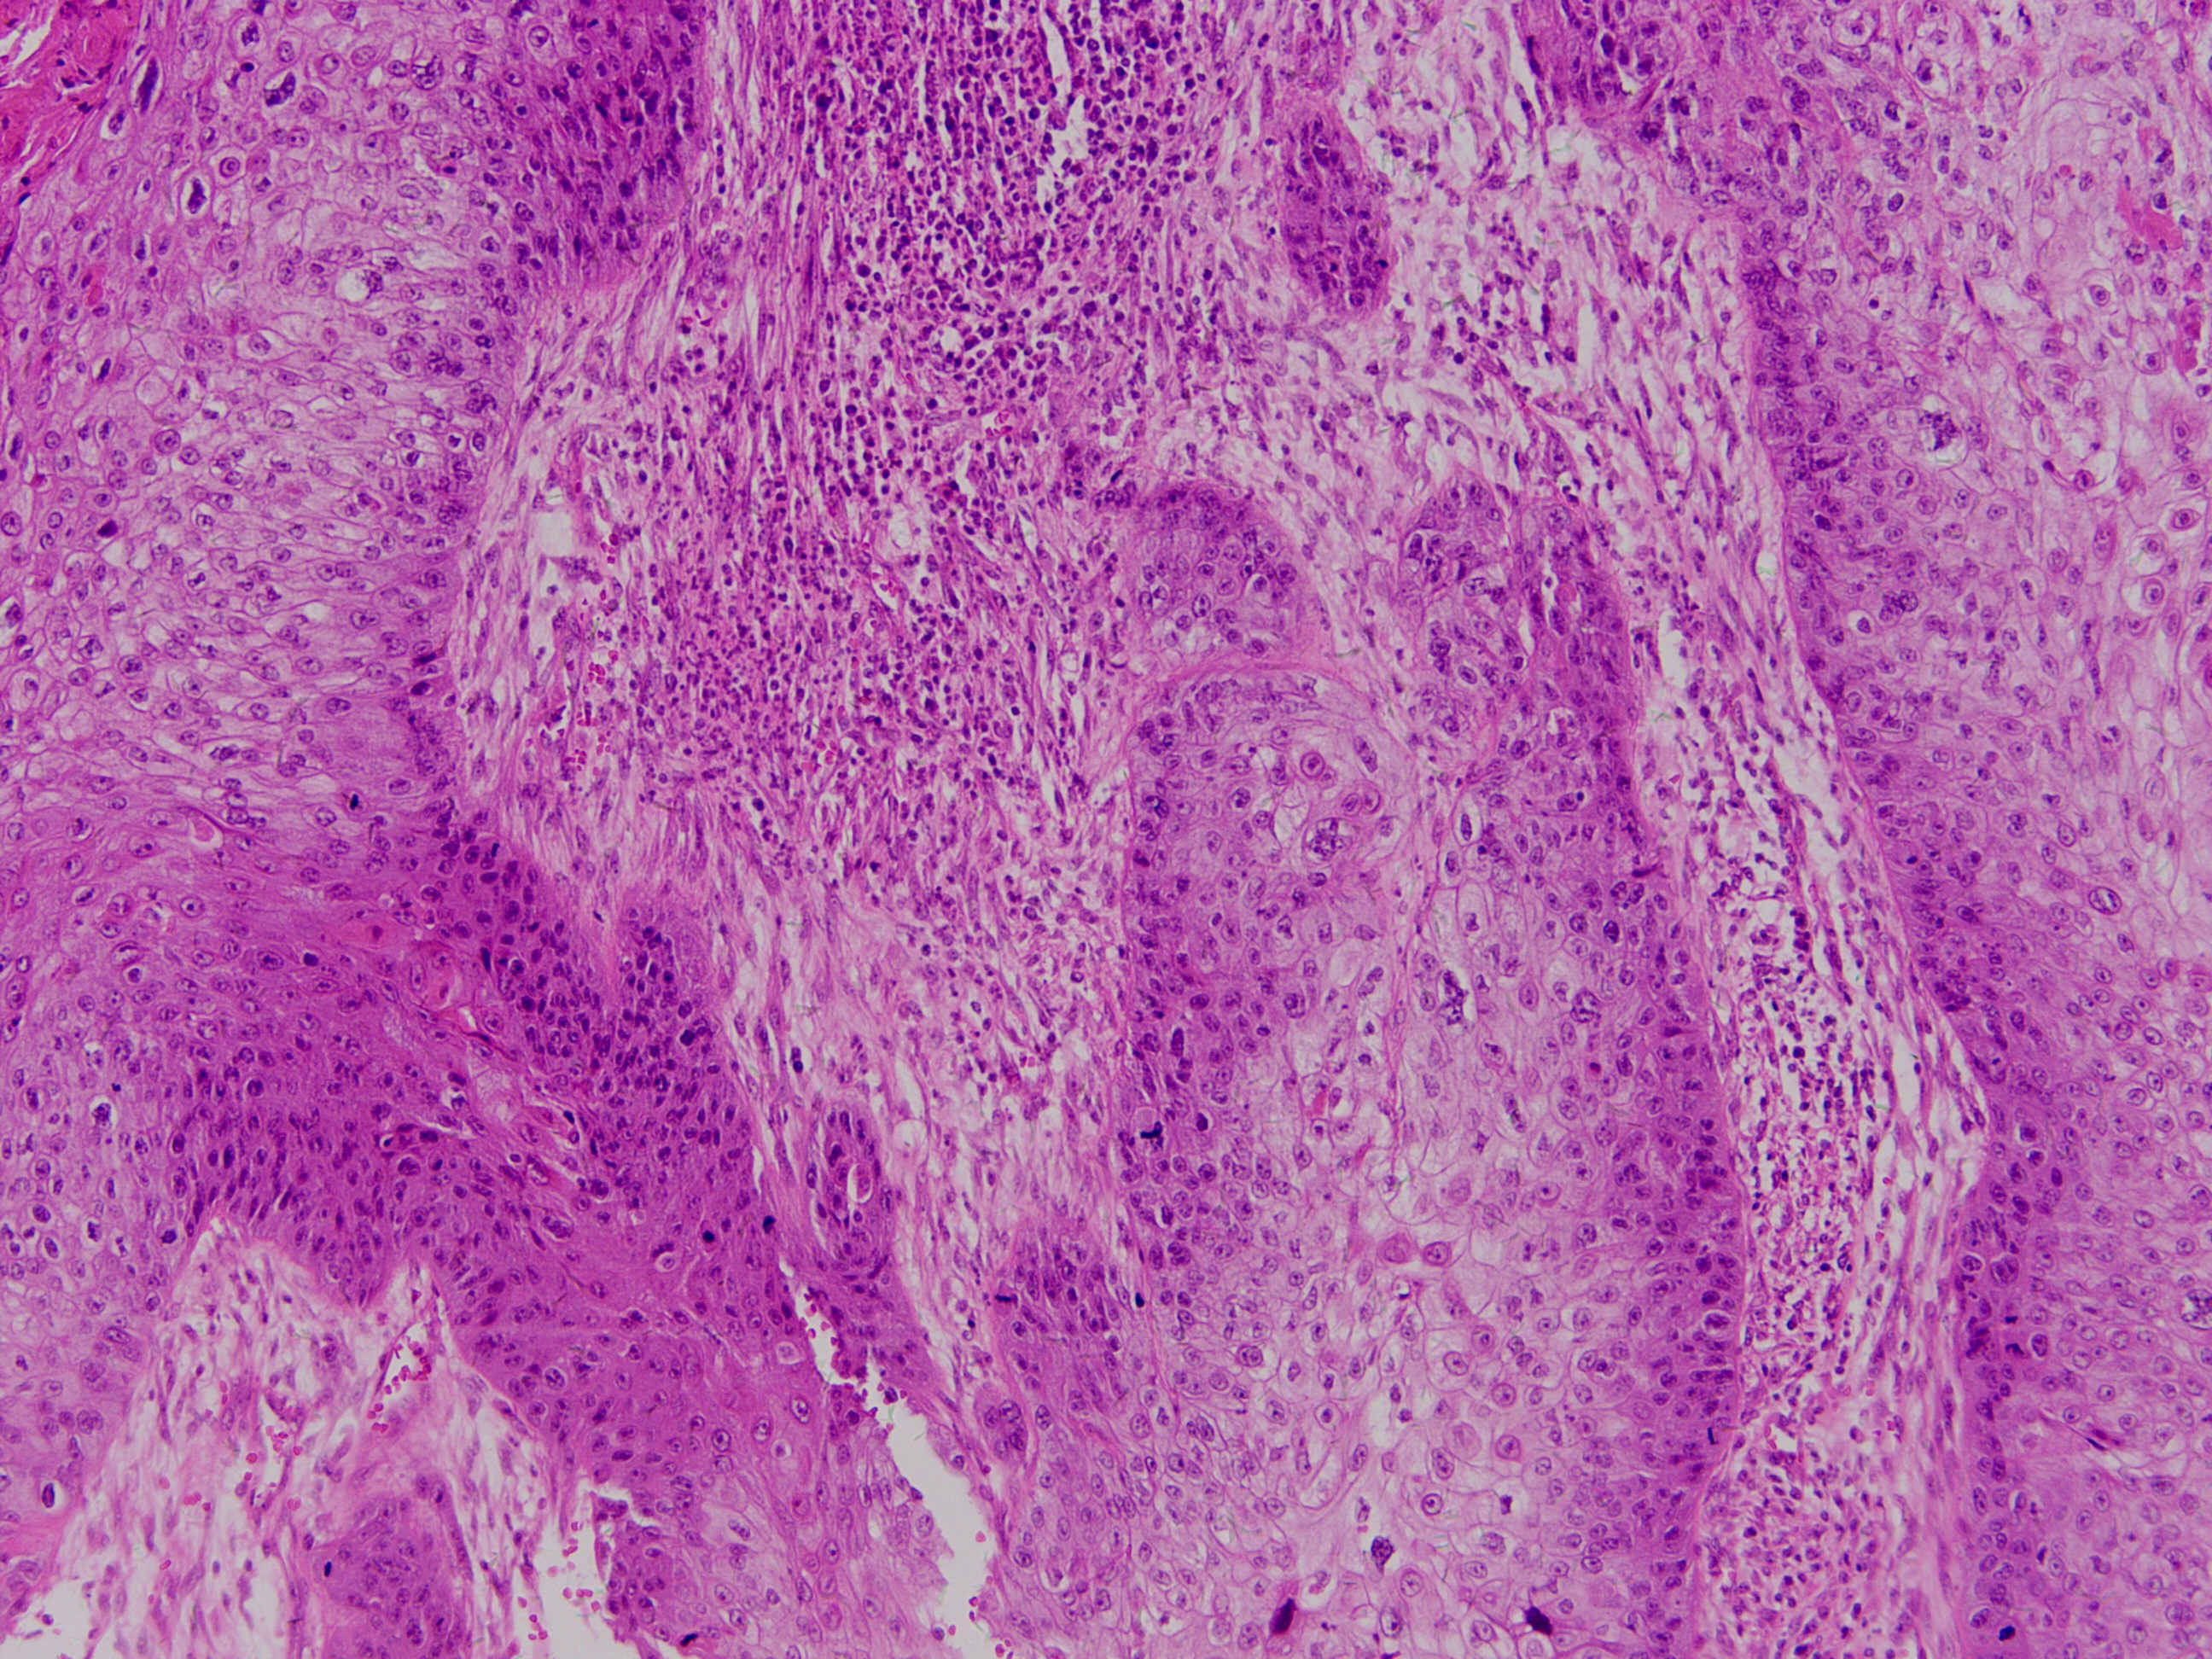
Above: ×100.
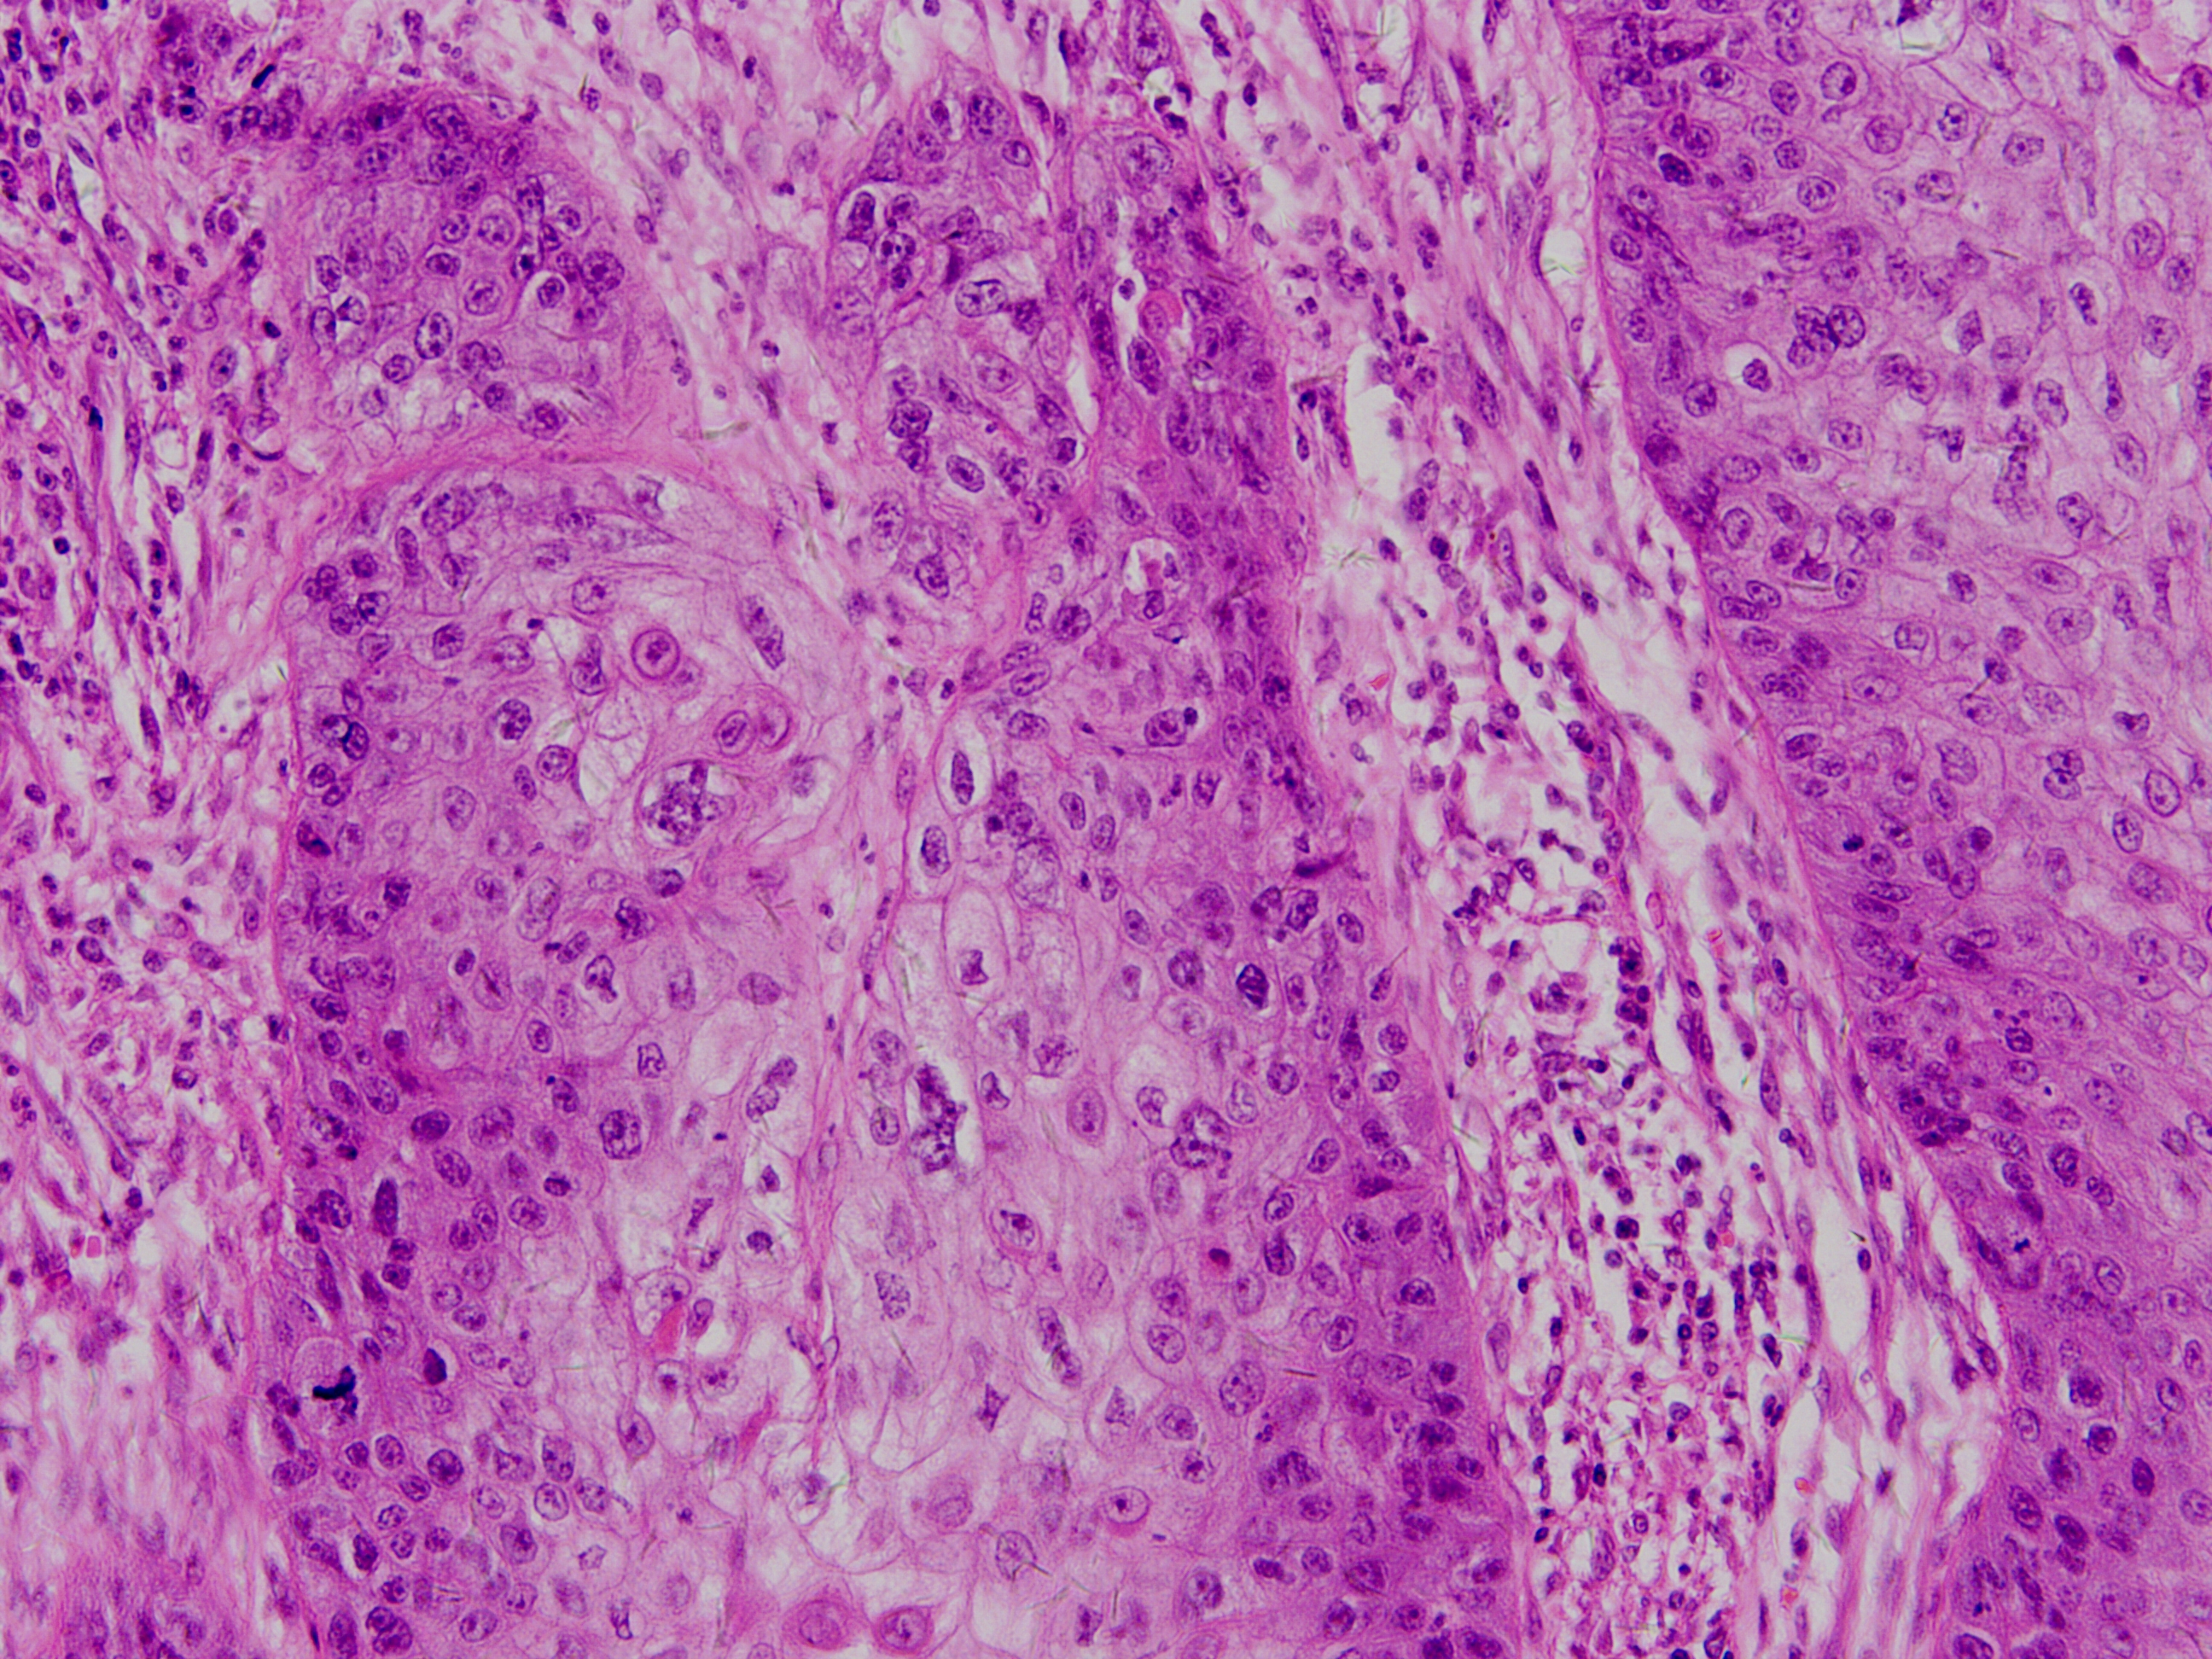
Above: ×200.
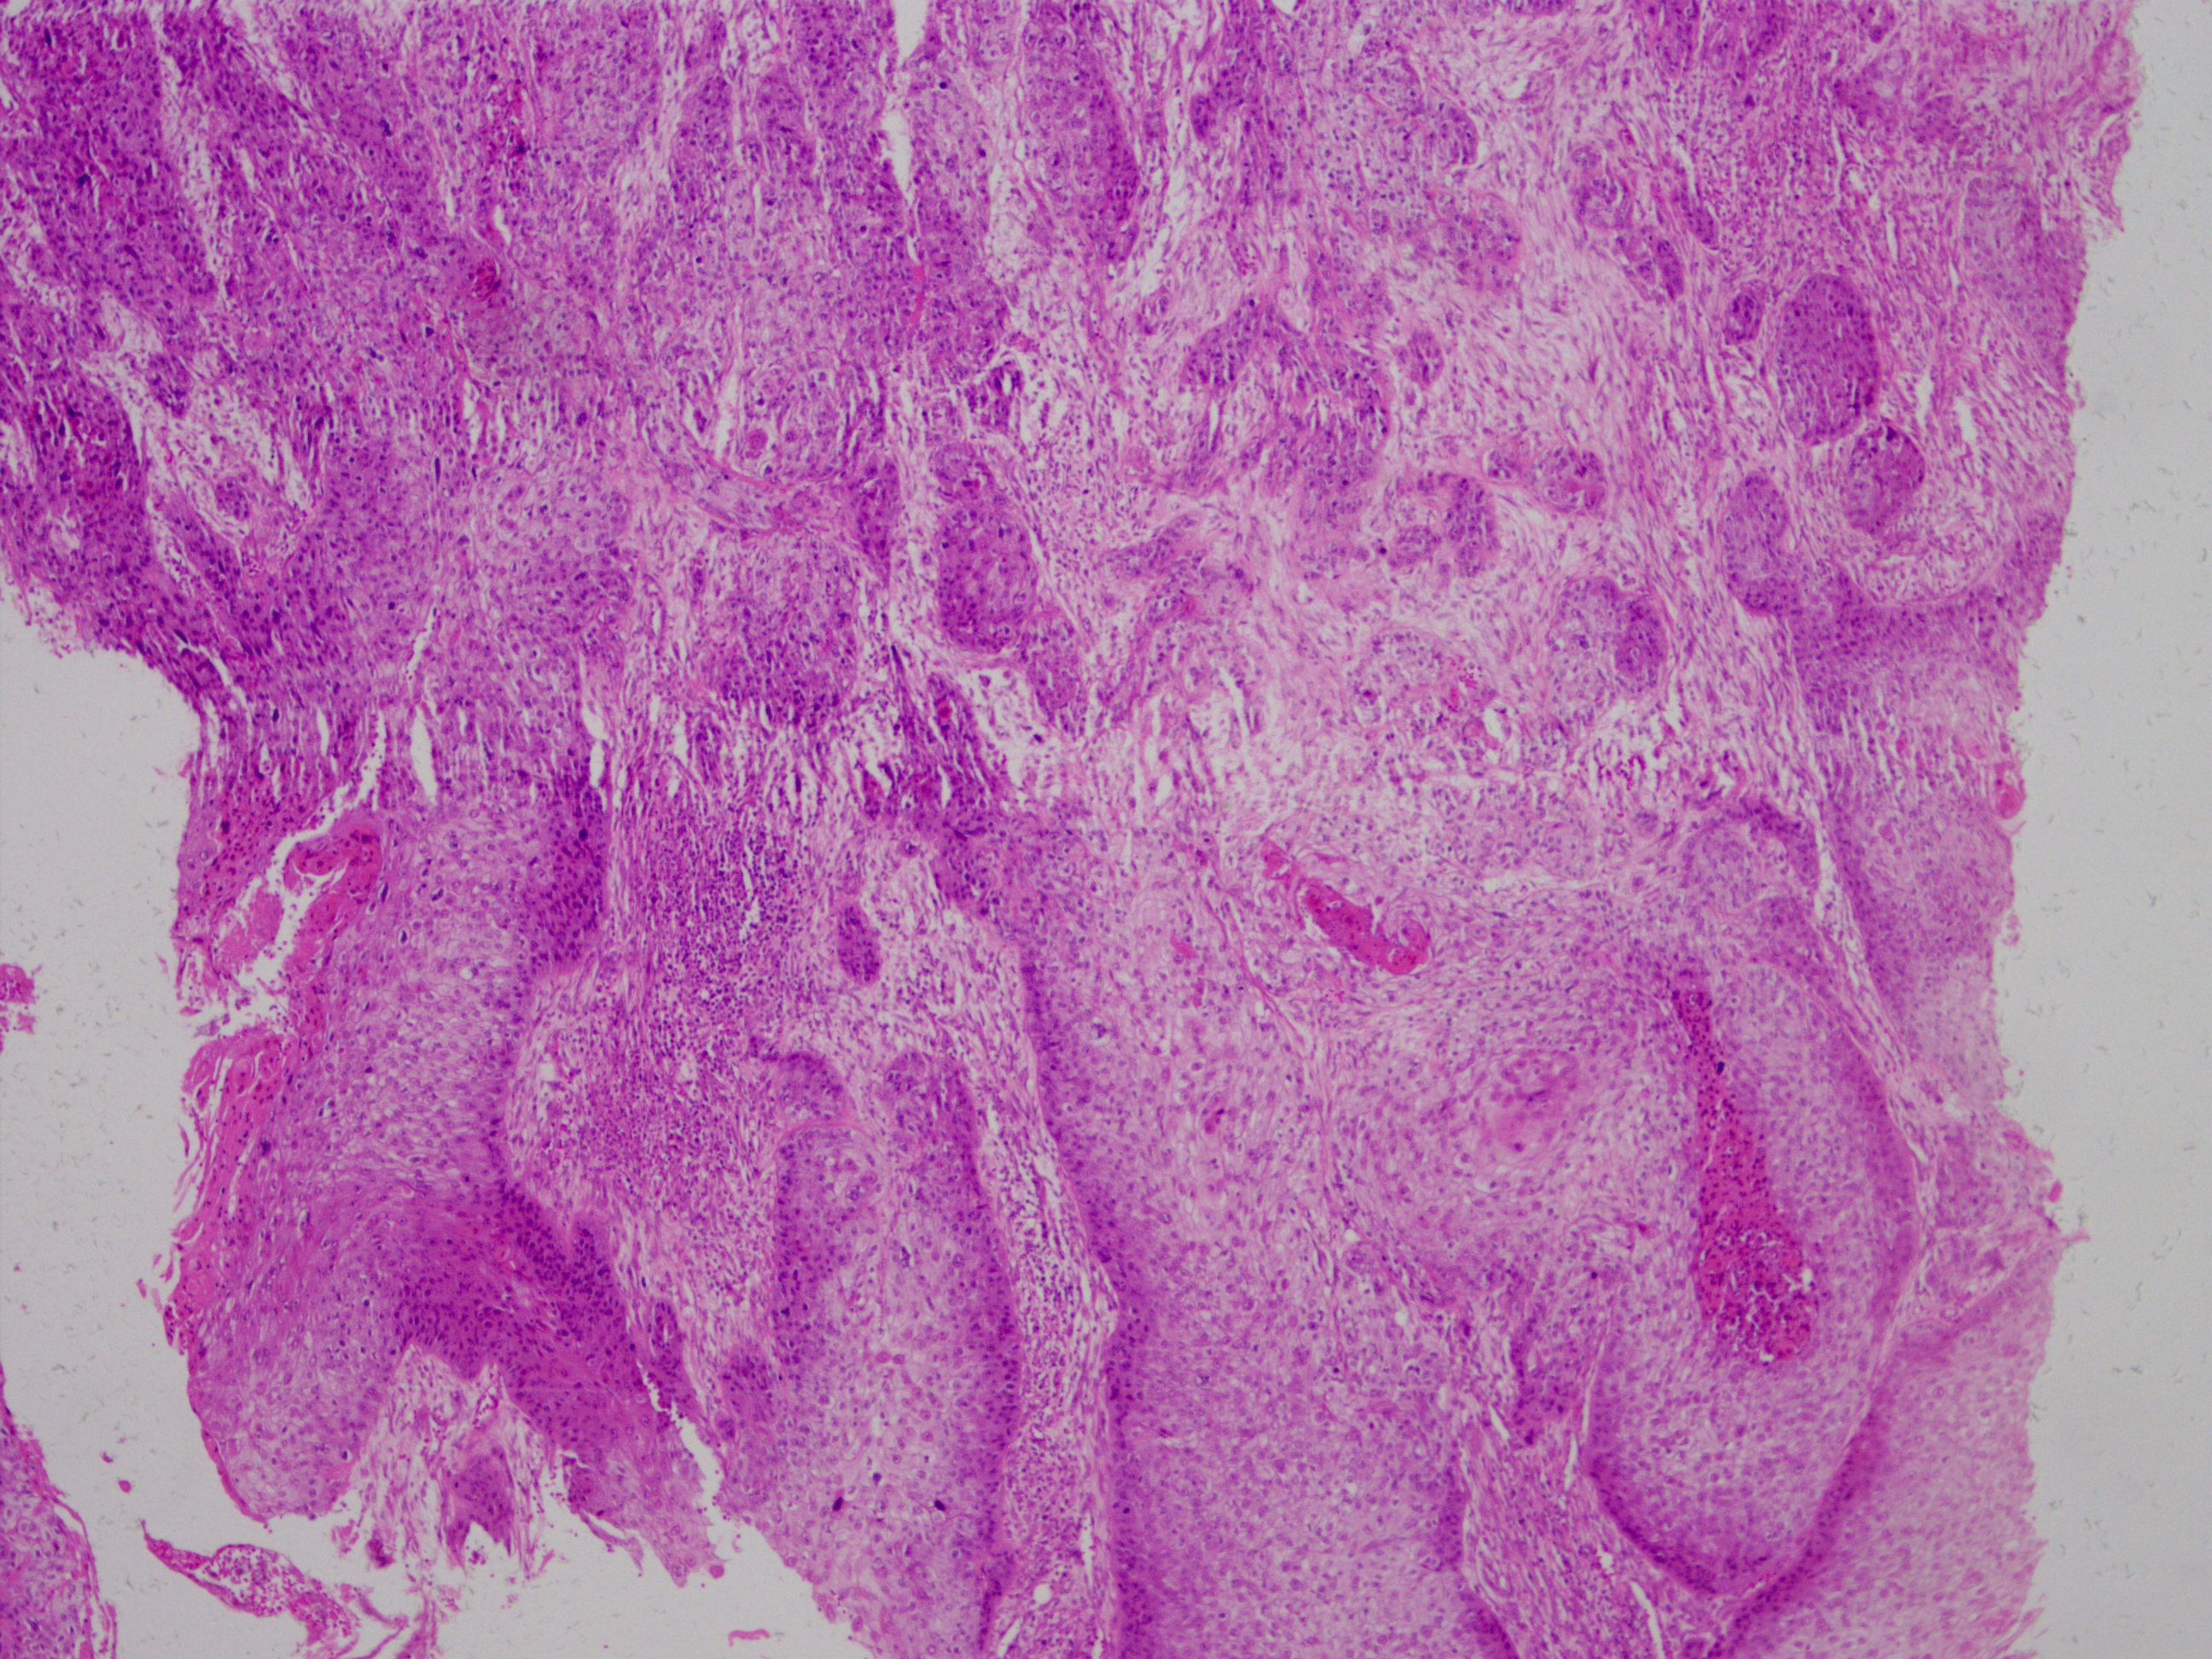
Above: ×40.
Hematoxylin and eosin section from the gingiva or jaw, with the tumor photographed through the microscope.
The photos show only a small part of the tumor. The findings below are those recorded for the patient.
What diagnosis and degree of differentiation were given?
Moderately differentiated squamous cell carcinoma of the gingiva or jaw.
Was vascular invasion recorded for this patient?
No, none was recorded.
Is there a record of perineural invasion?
No.
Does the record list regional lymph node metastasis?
No.
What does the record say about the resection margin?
Clear of tumor.